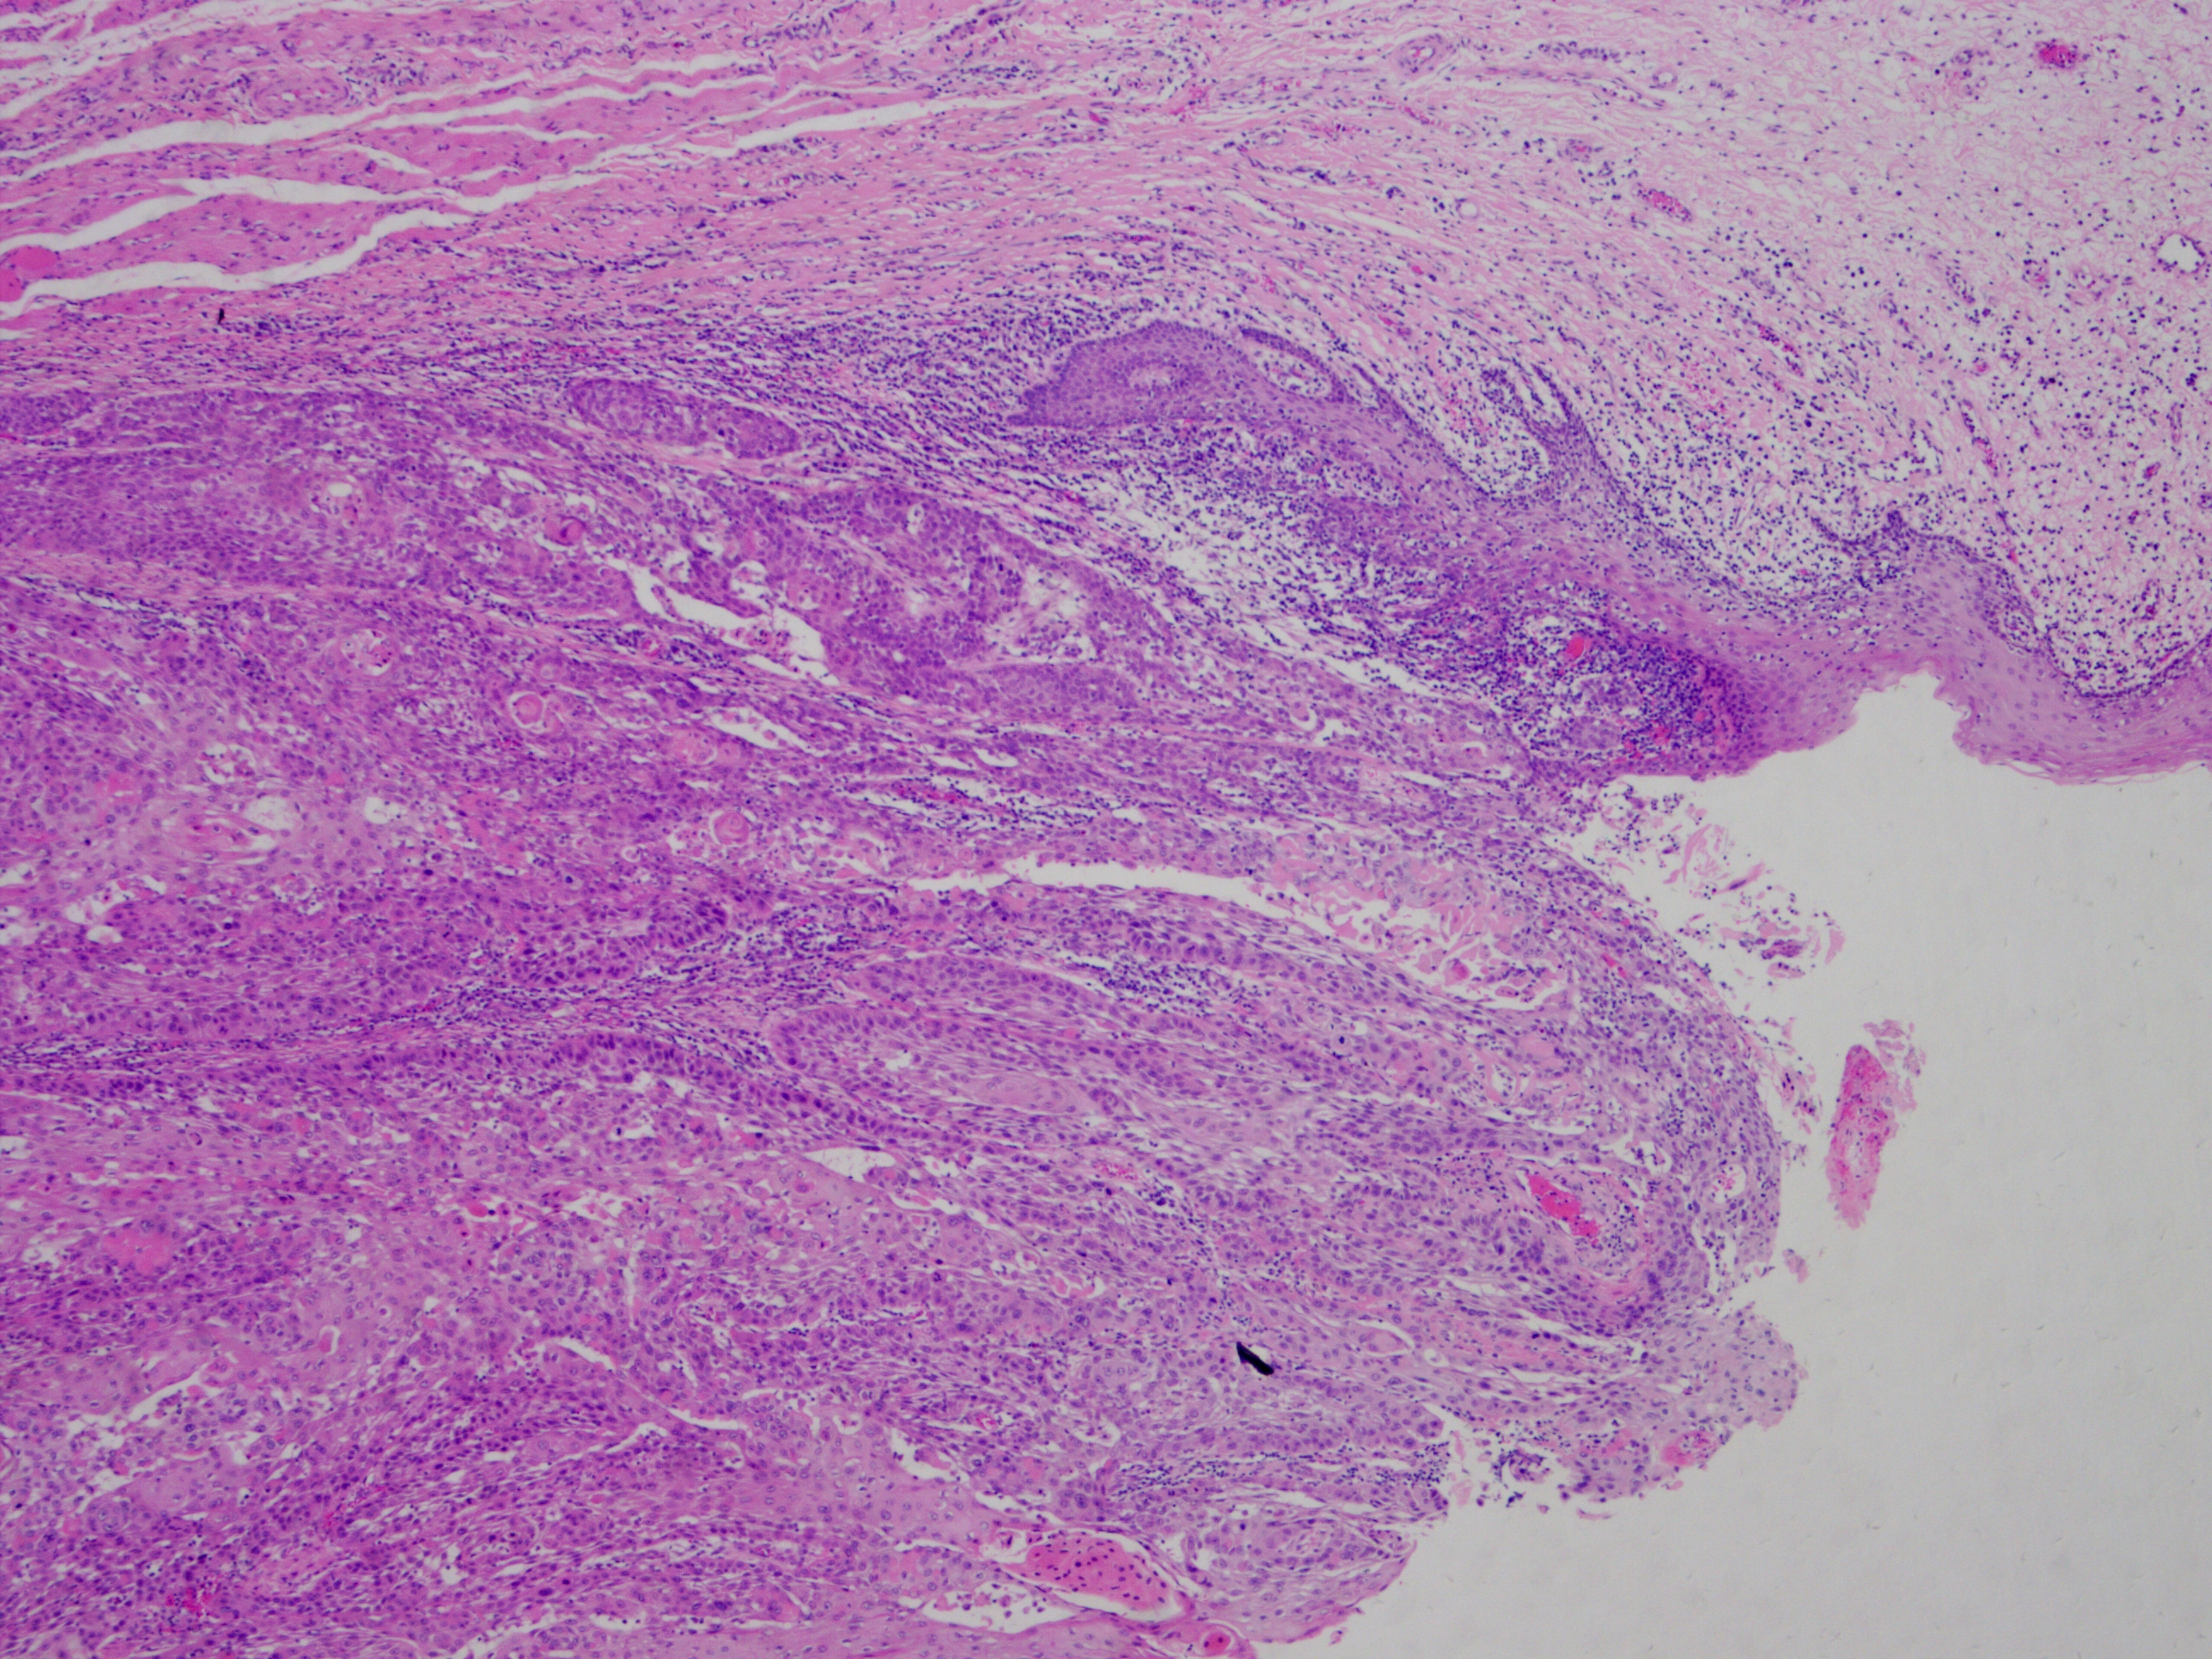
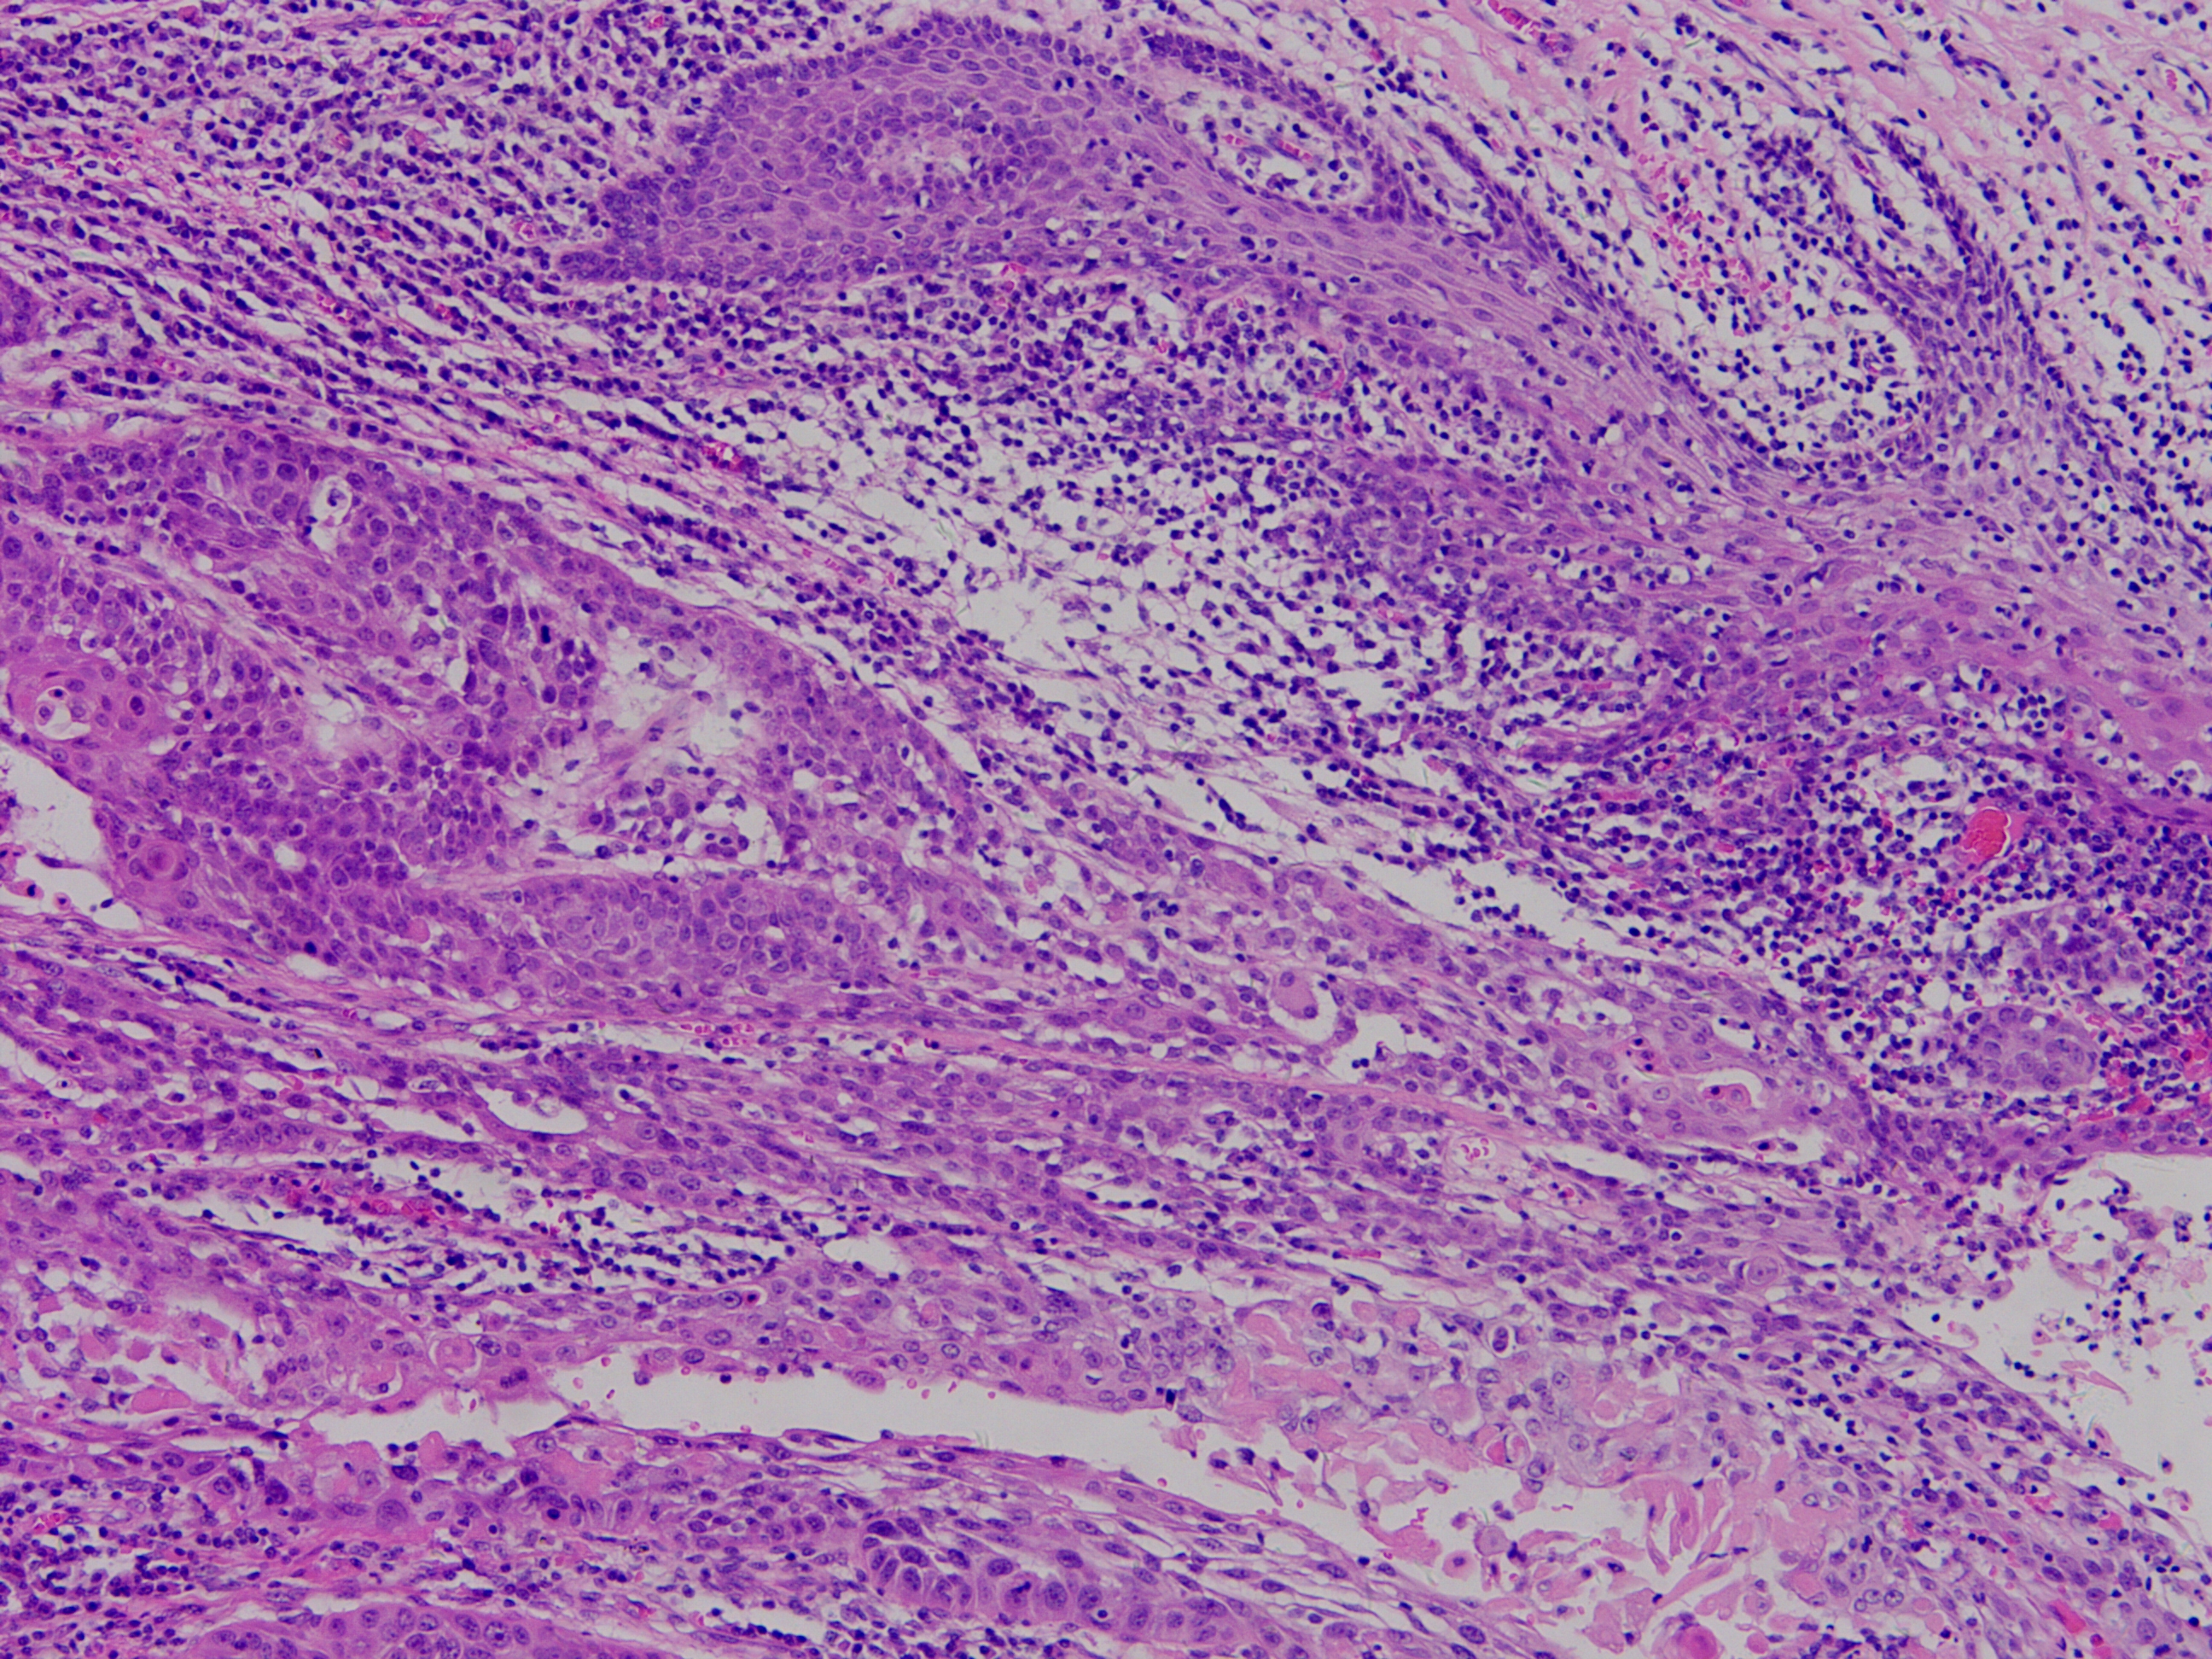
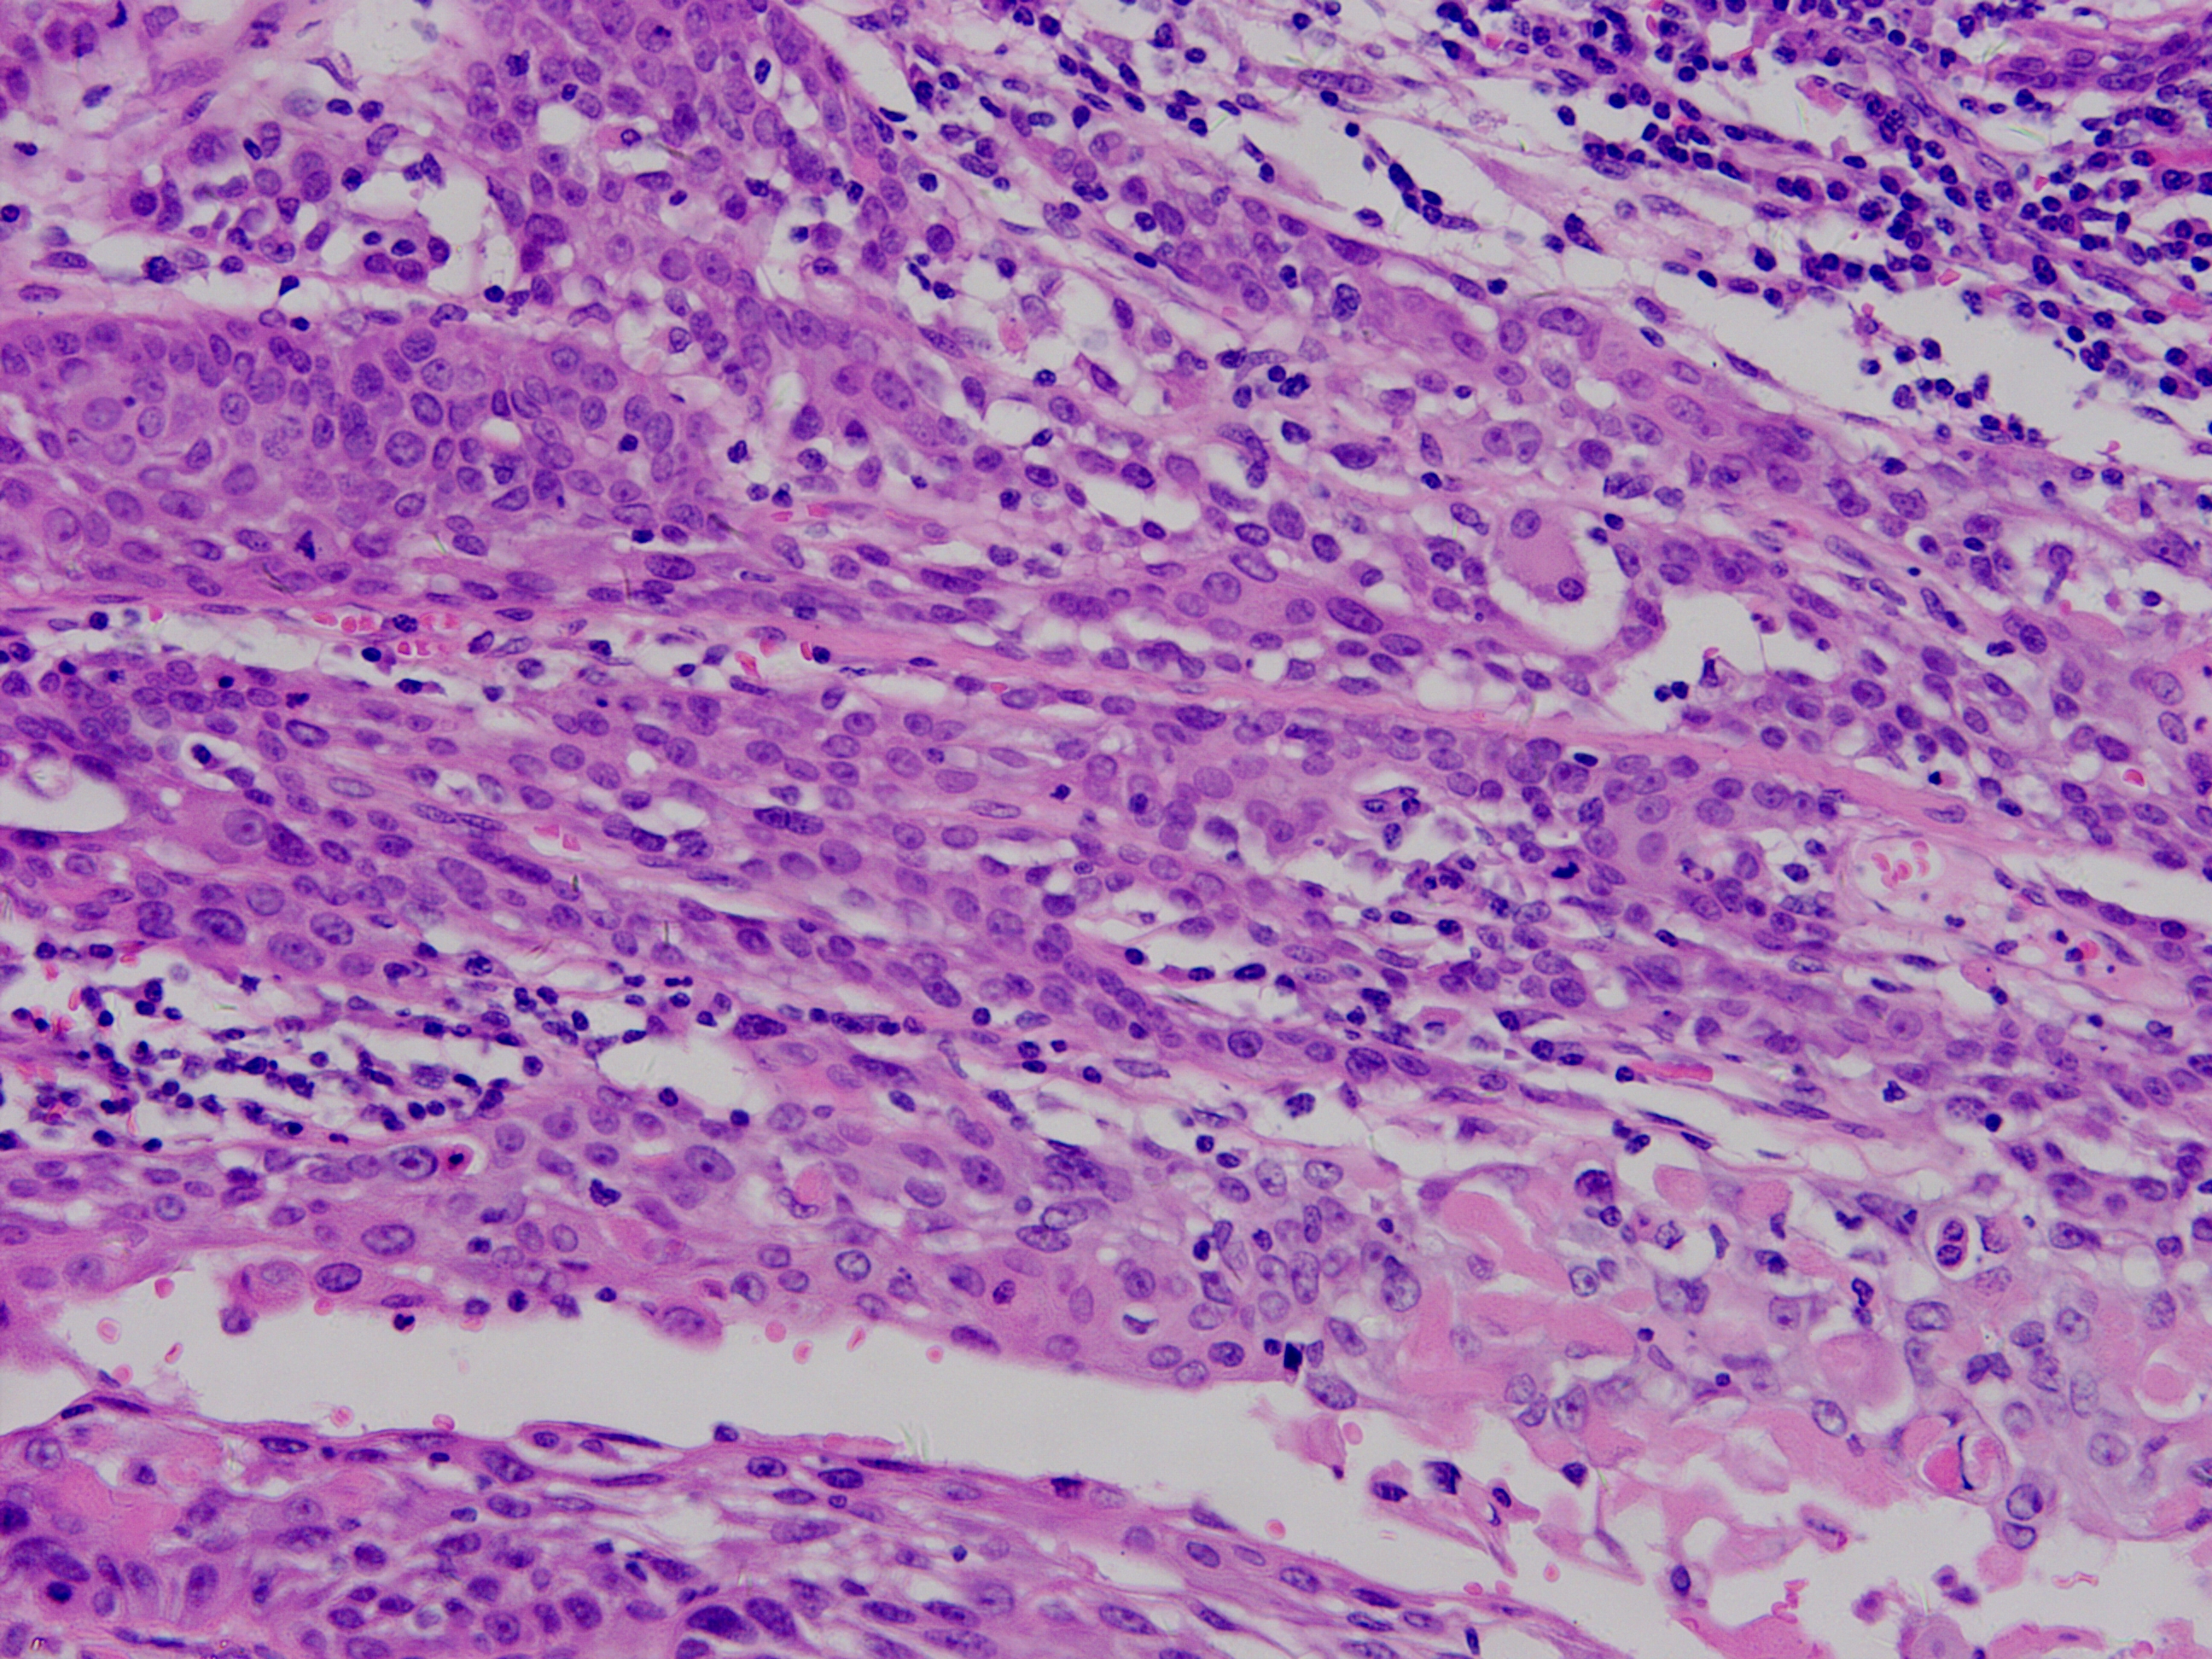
Paraffin section from the gingiva or jaw, H&E: three microscope photos from the tumor using 4x, 10x and 20x objectives, in that order.
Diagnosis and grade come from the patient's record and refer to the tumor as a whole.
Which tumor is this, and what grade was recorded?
Squamous cell carcinoma (SCC), moderately differentiated.